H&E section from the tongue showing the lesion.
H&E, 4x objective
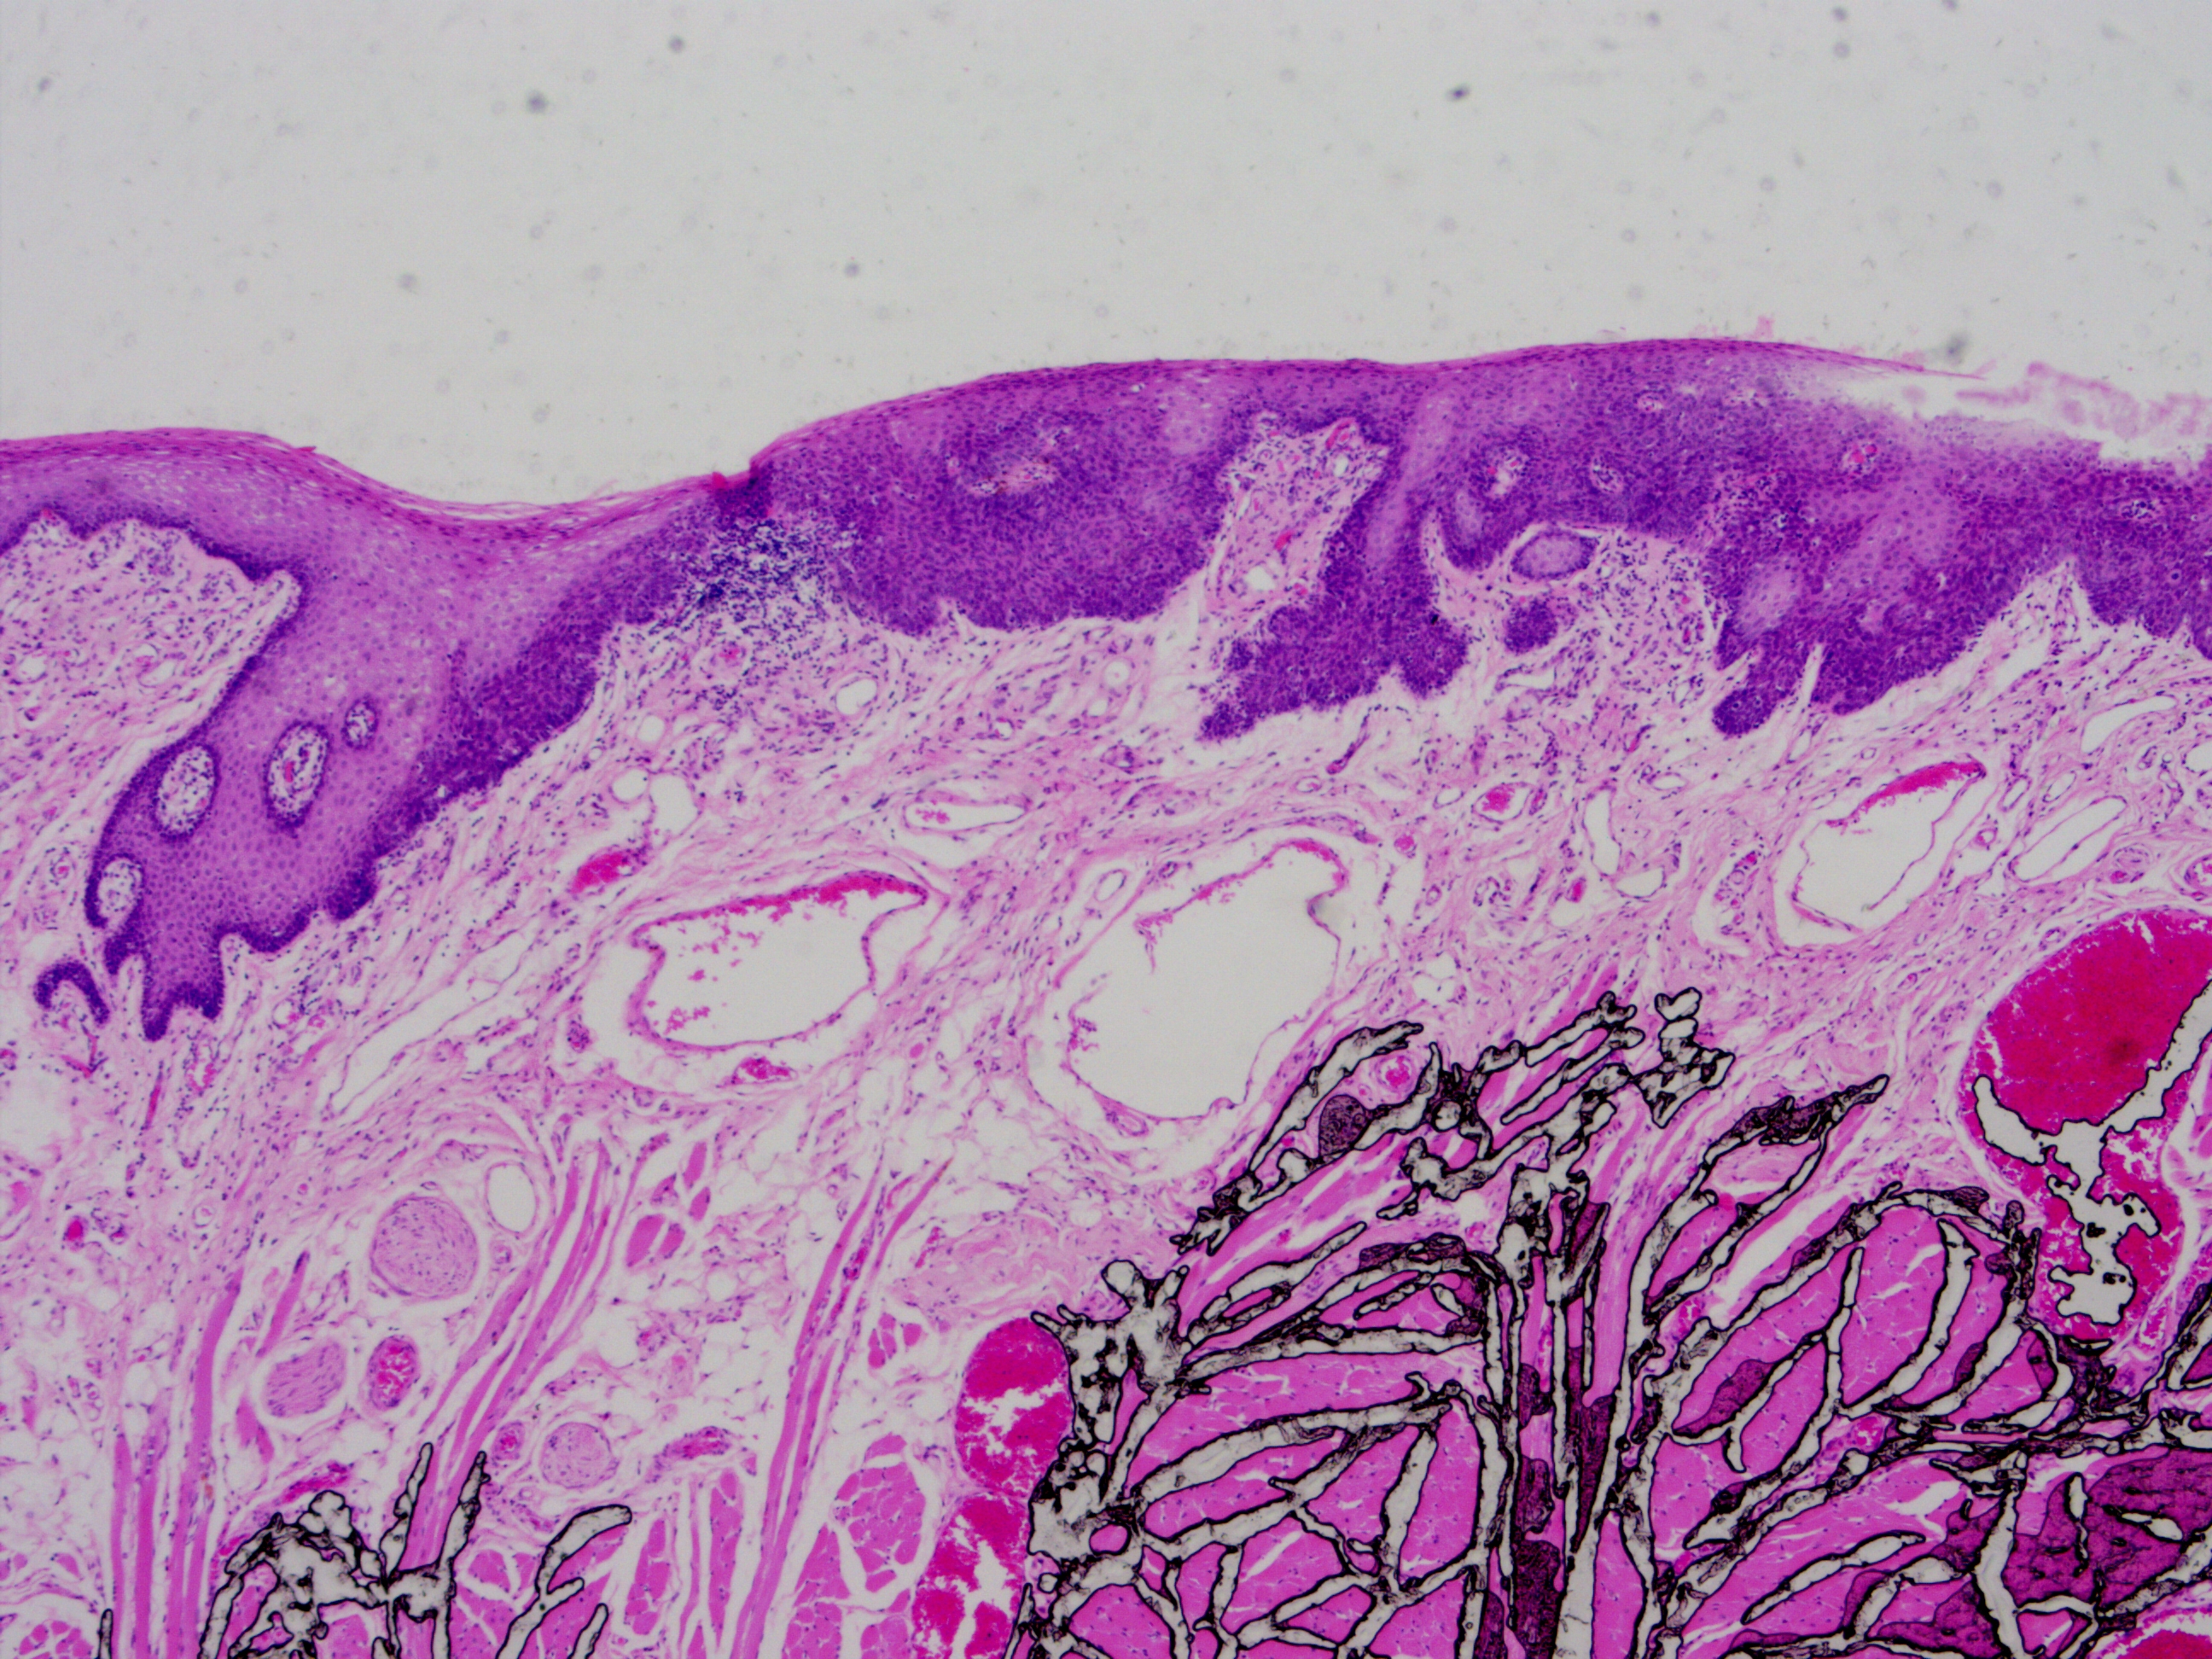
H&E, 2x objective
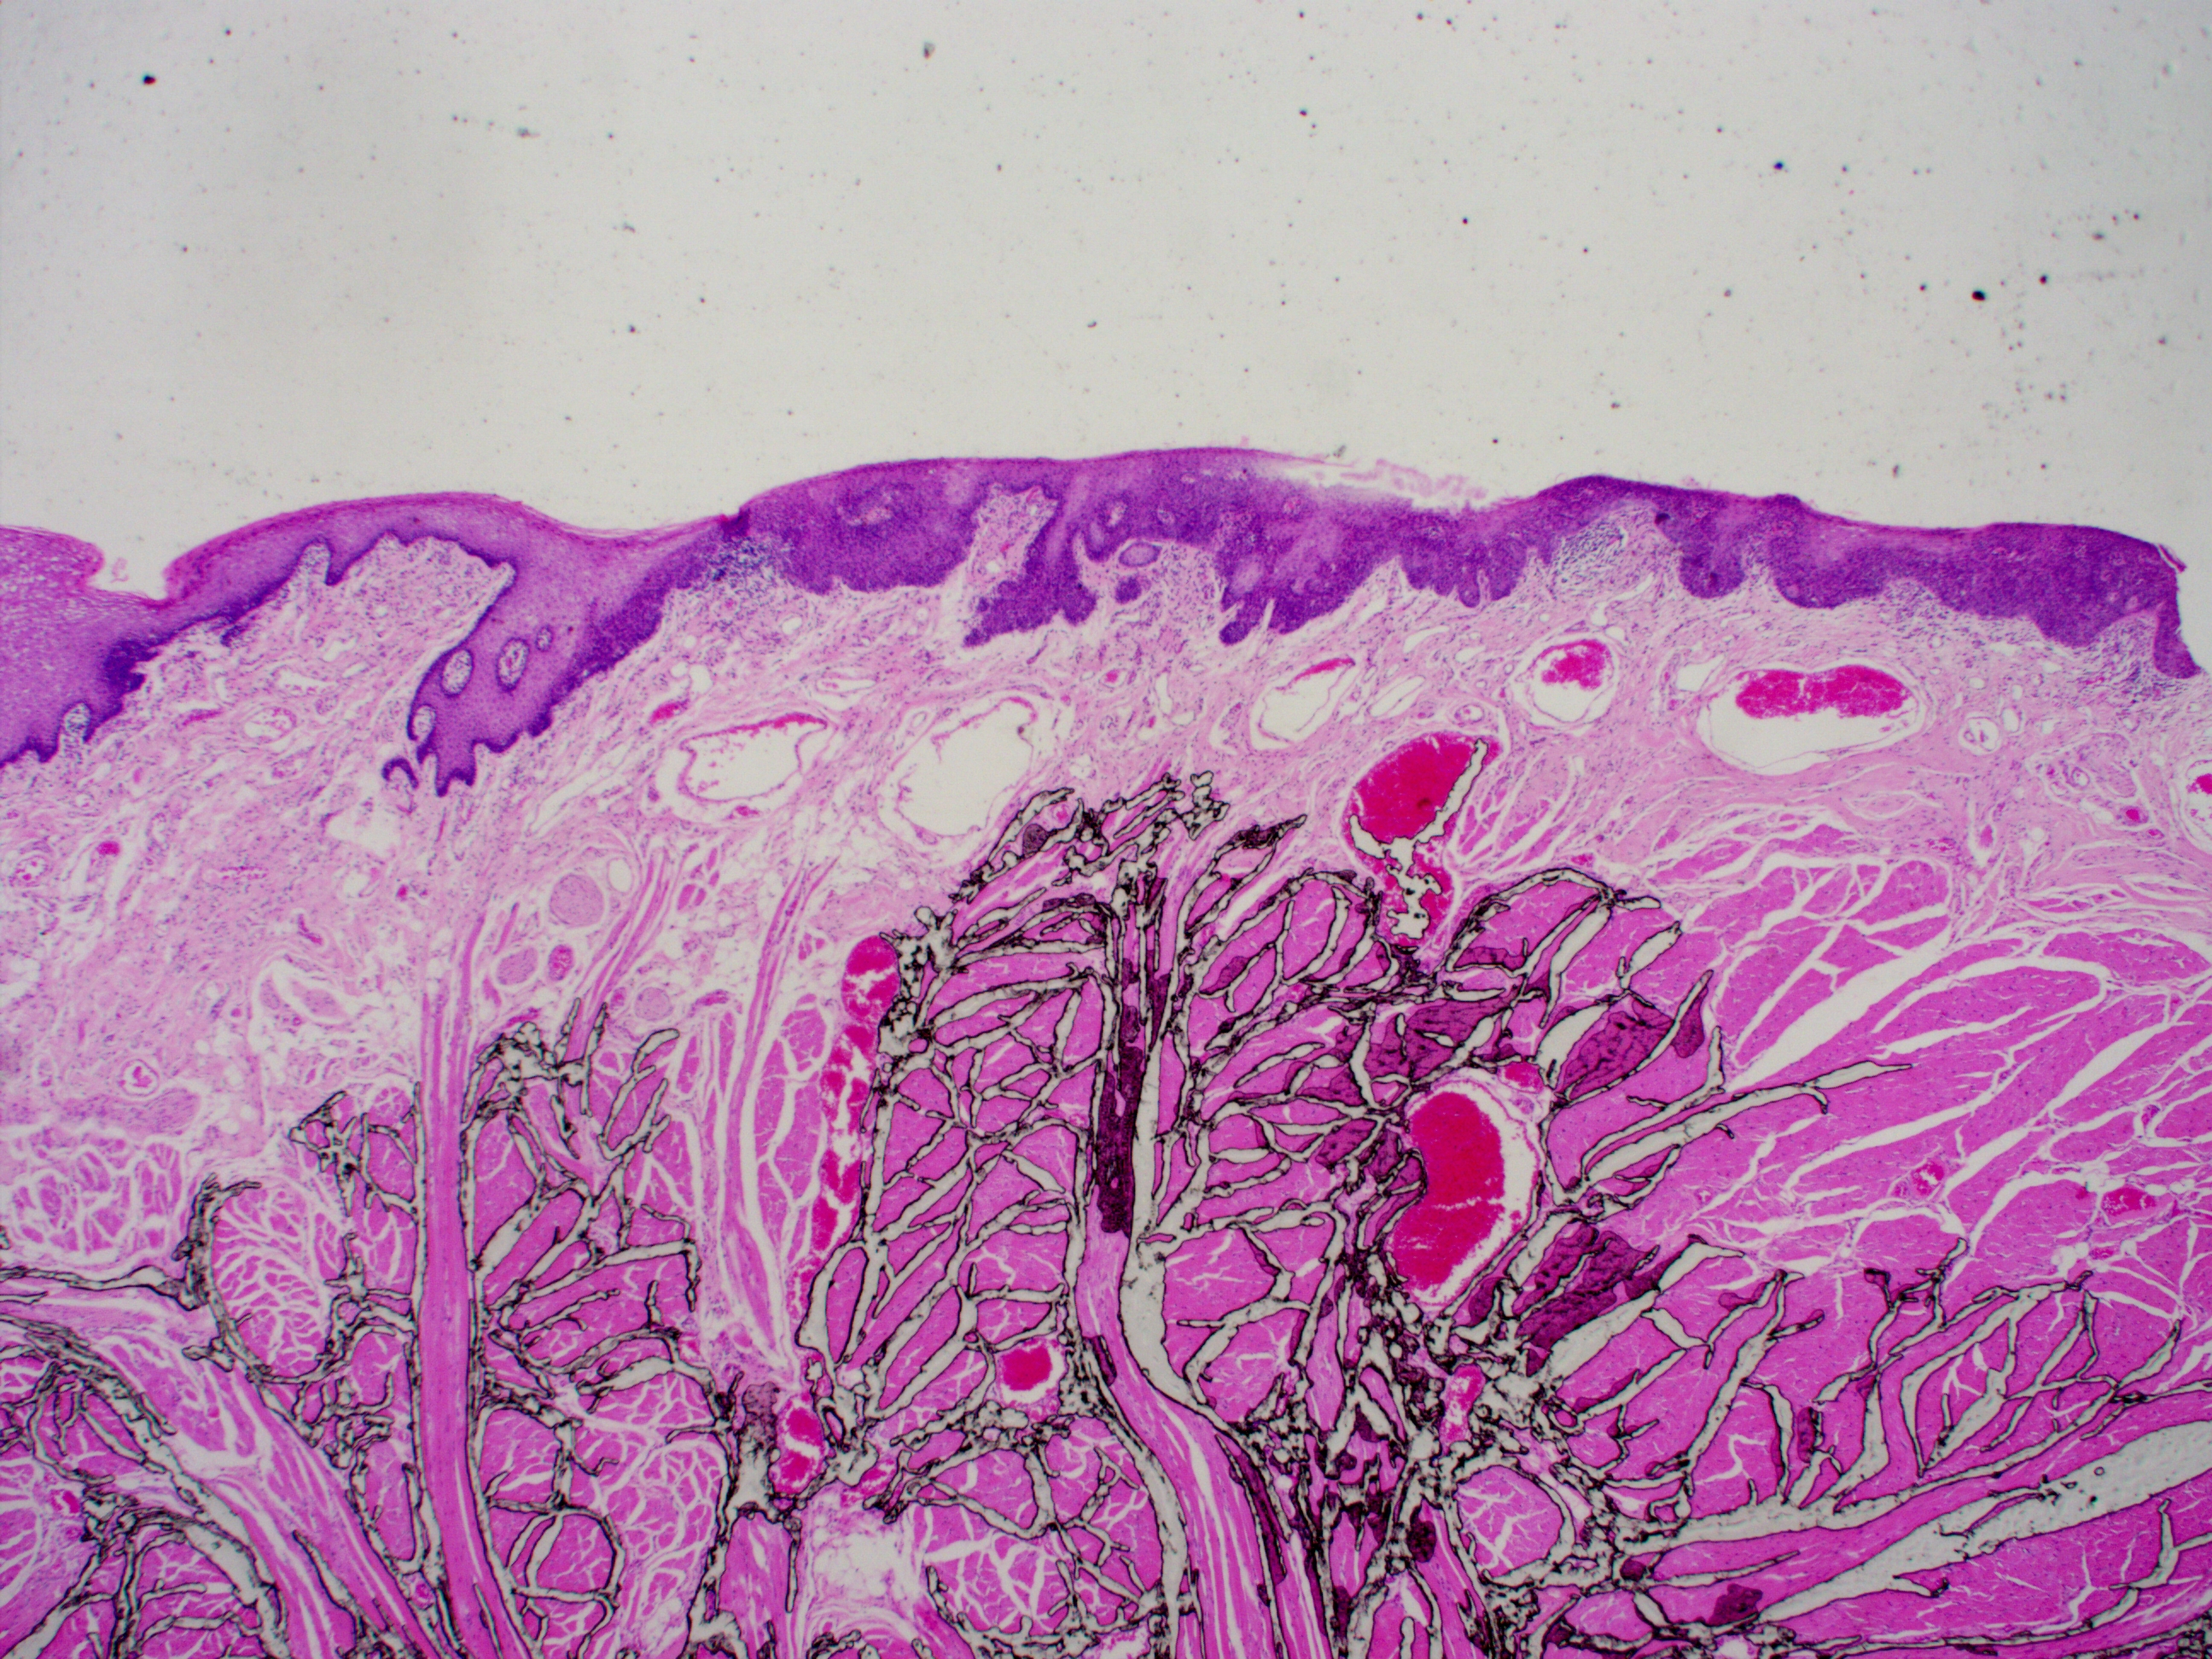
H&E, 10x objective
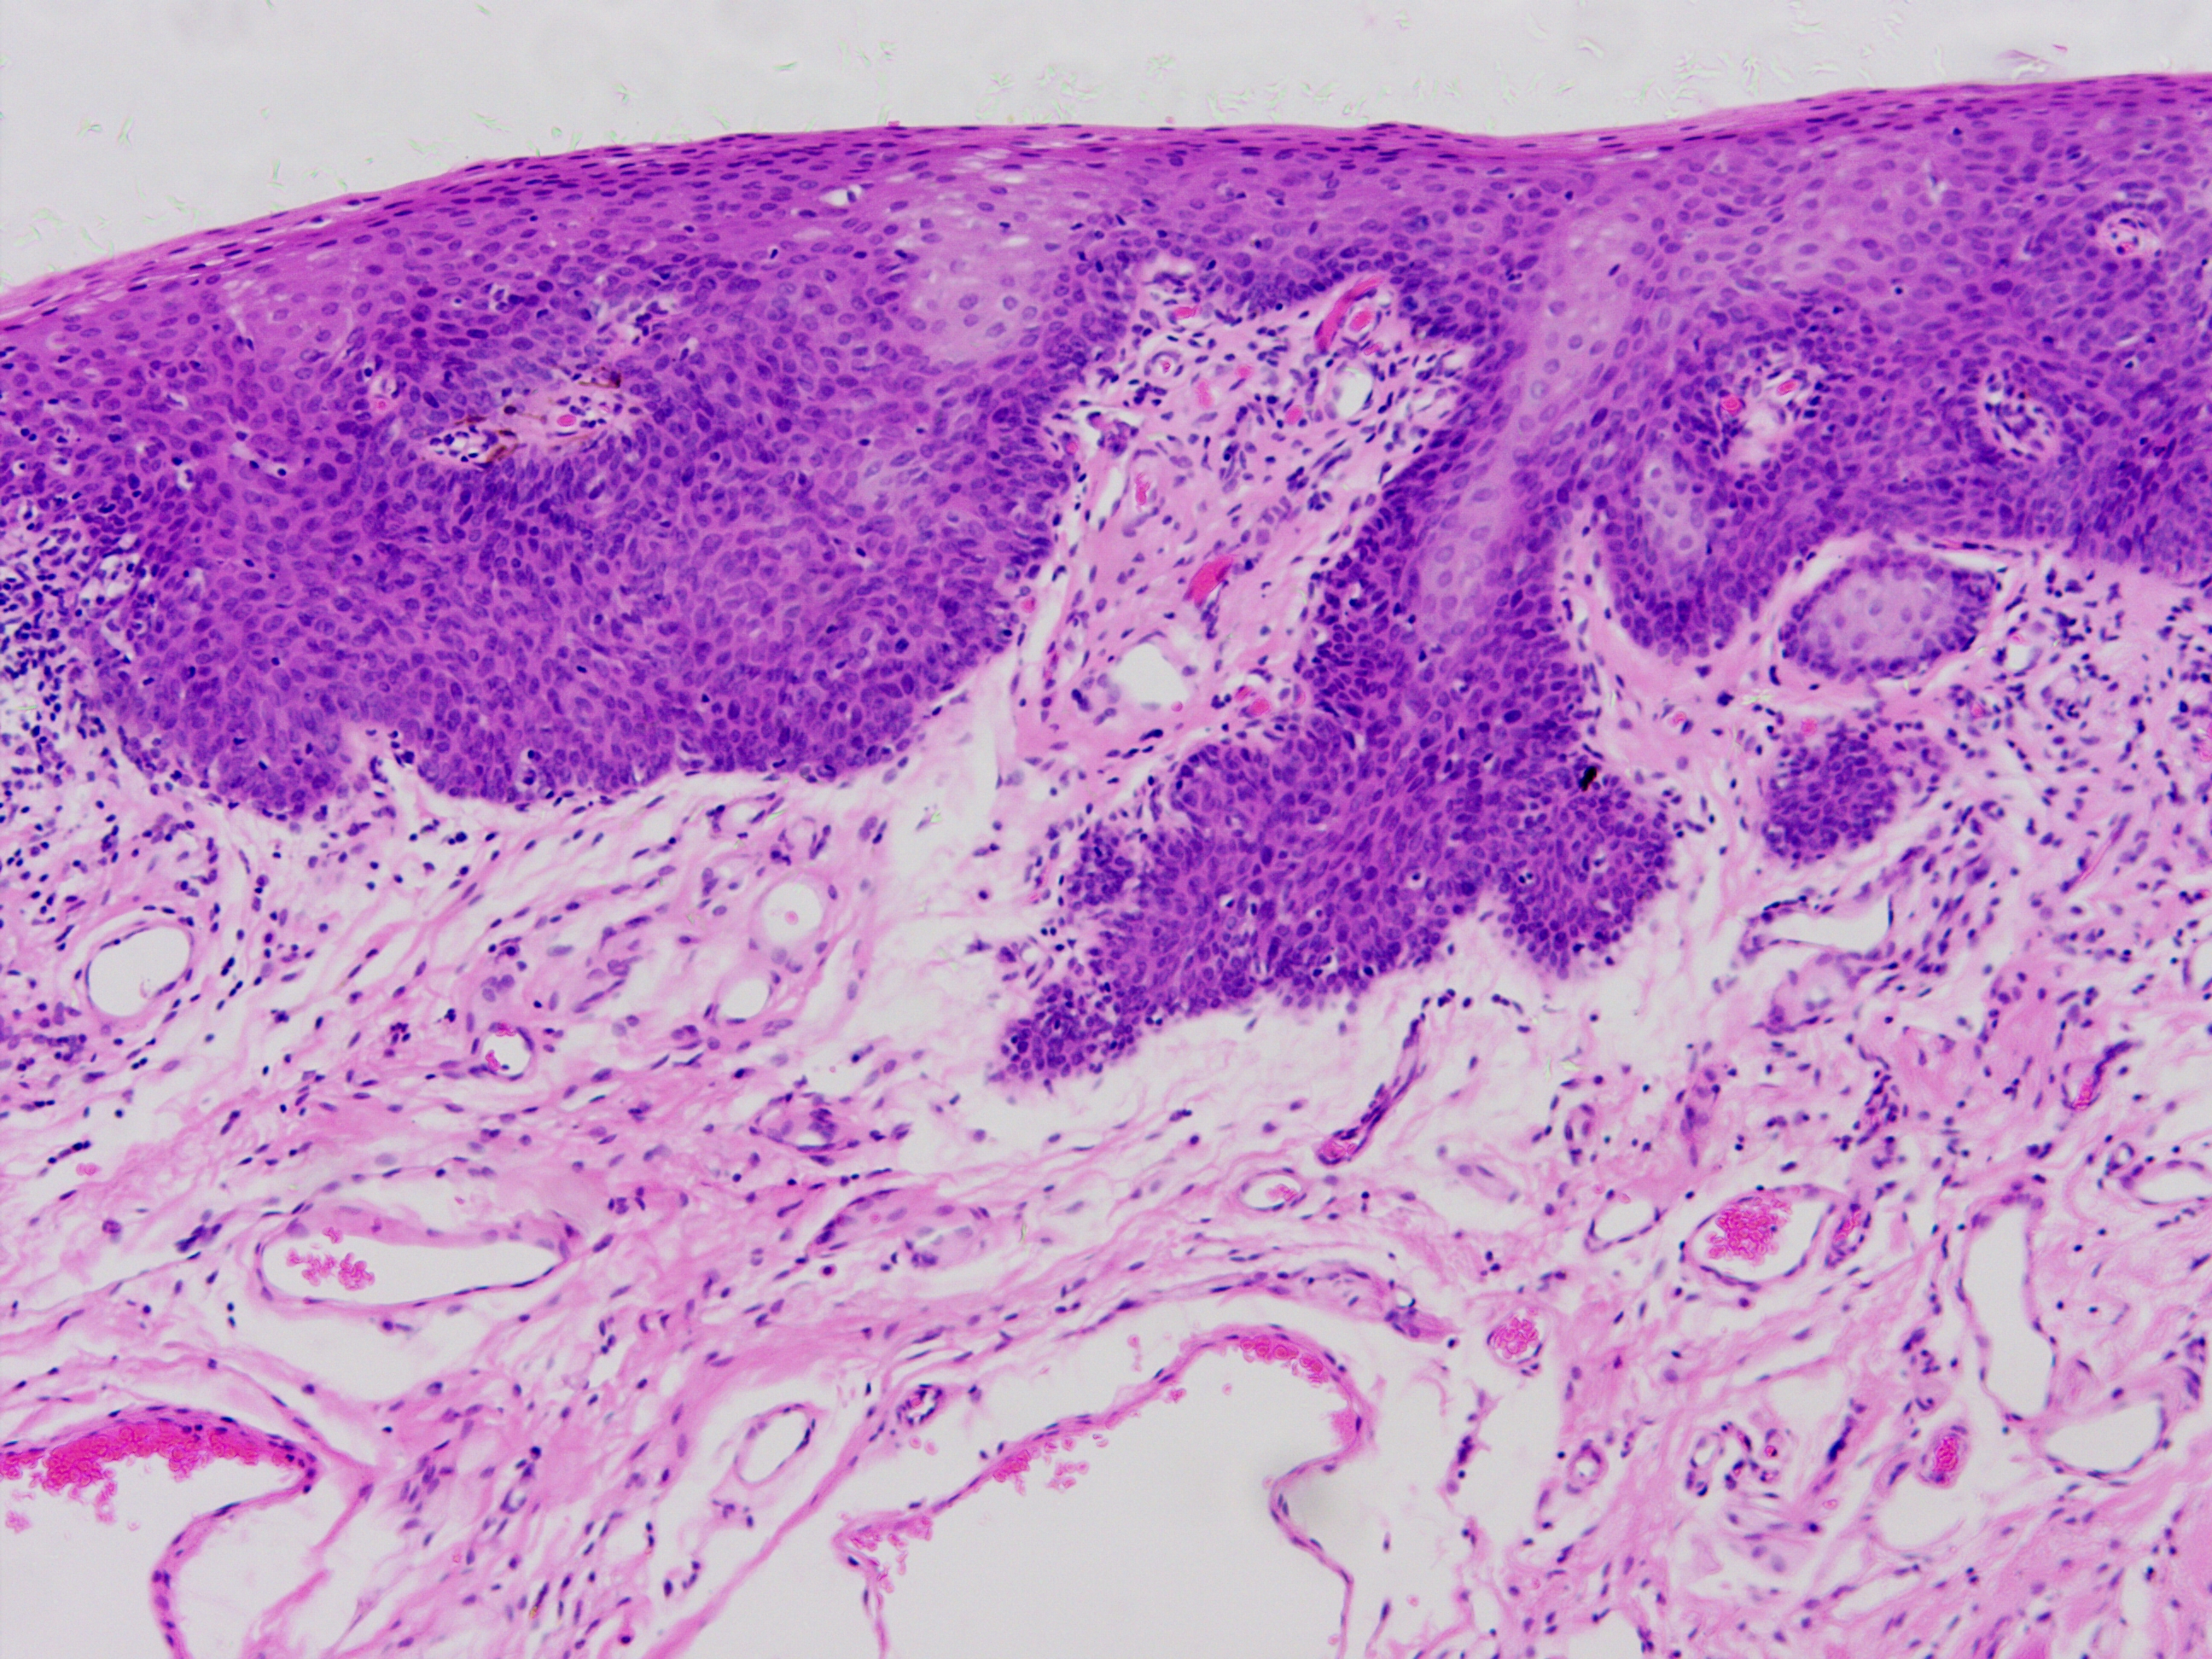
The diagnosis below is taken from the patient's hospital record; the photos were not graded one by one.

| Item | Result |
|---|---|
| Diagnosis | squamous cell carcinoma |
| Differentiation | well differentiated |